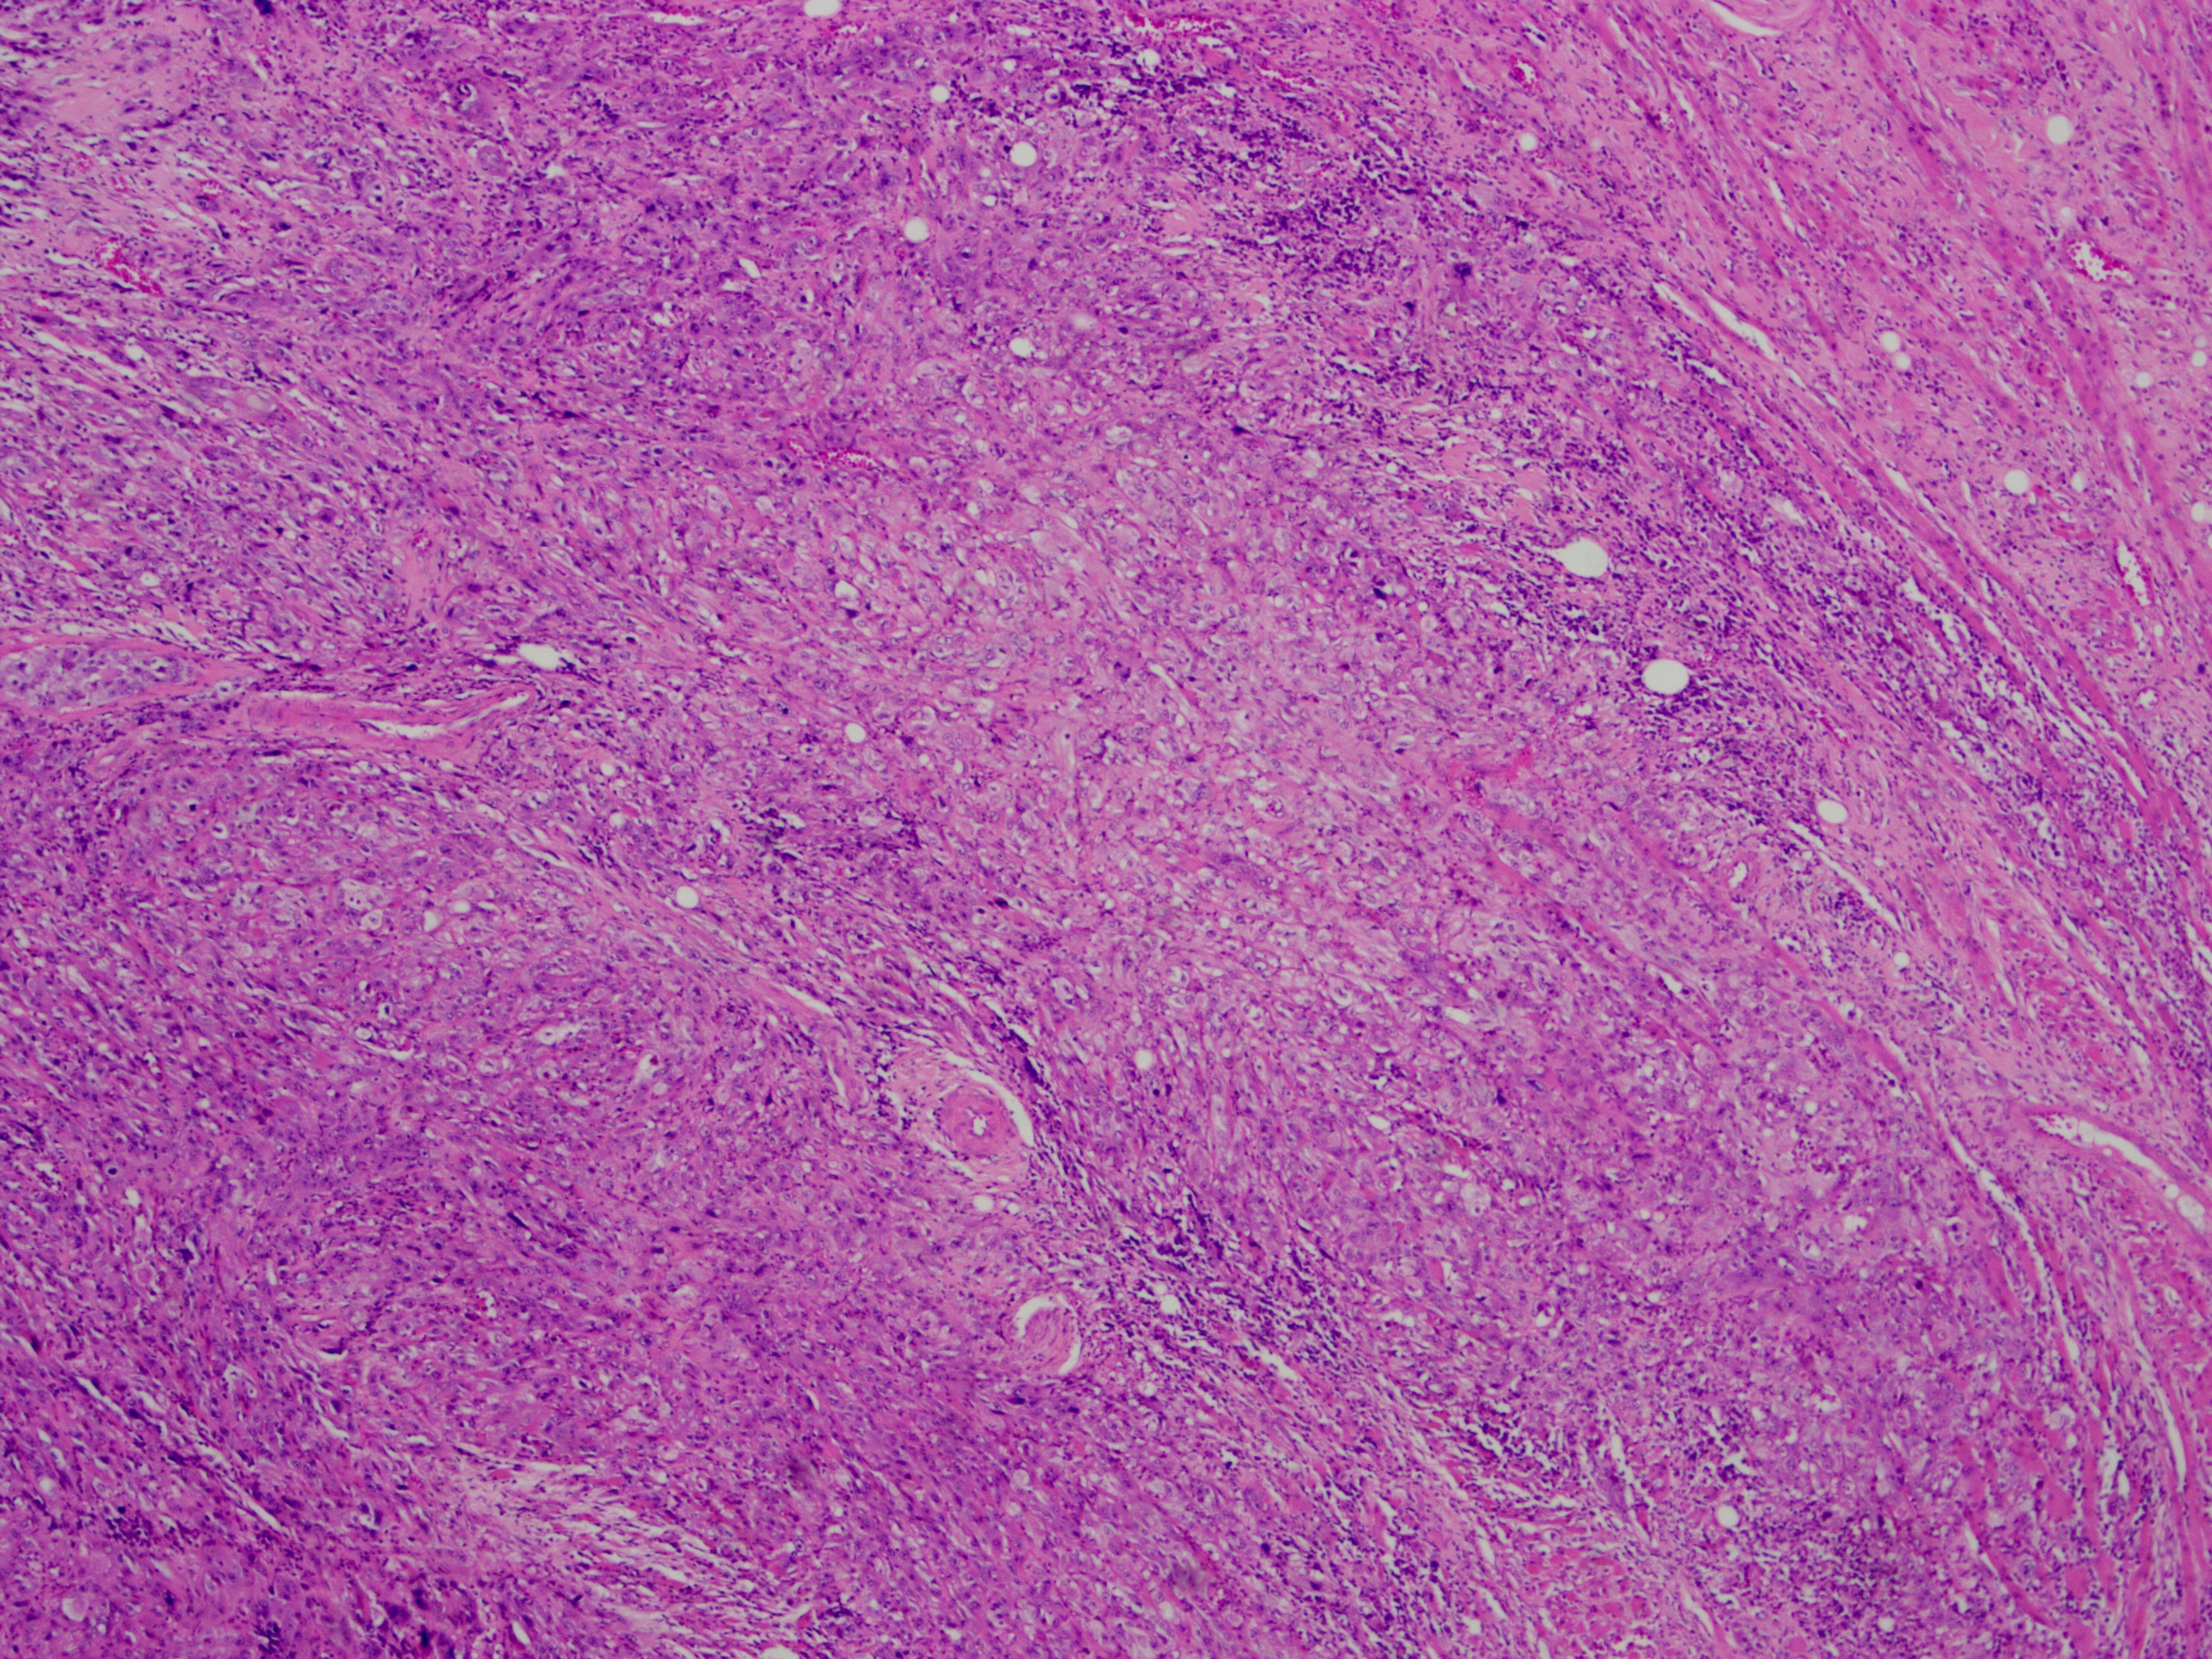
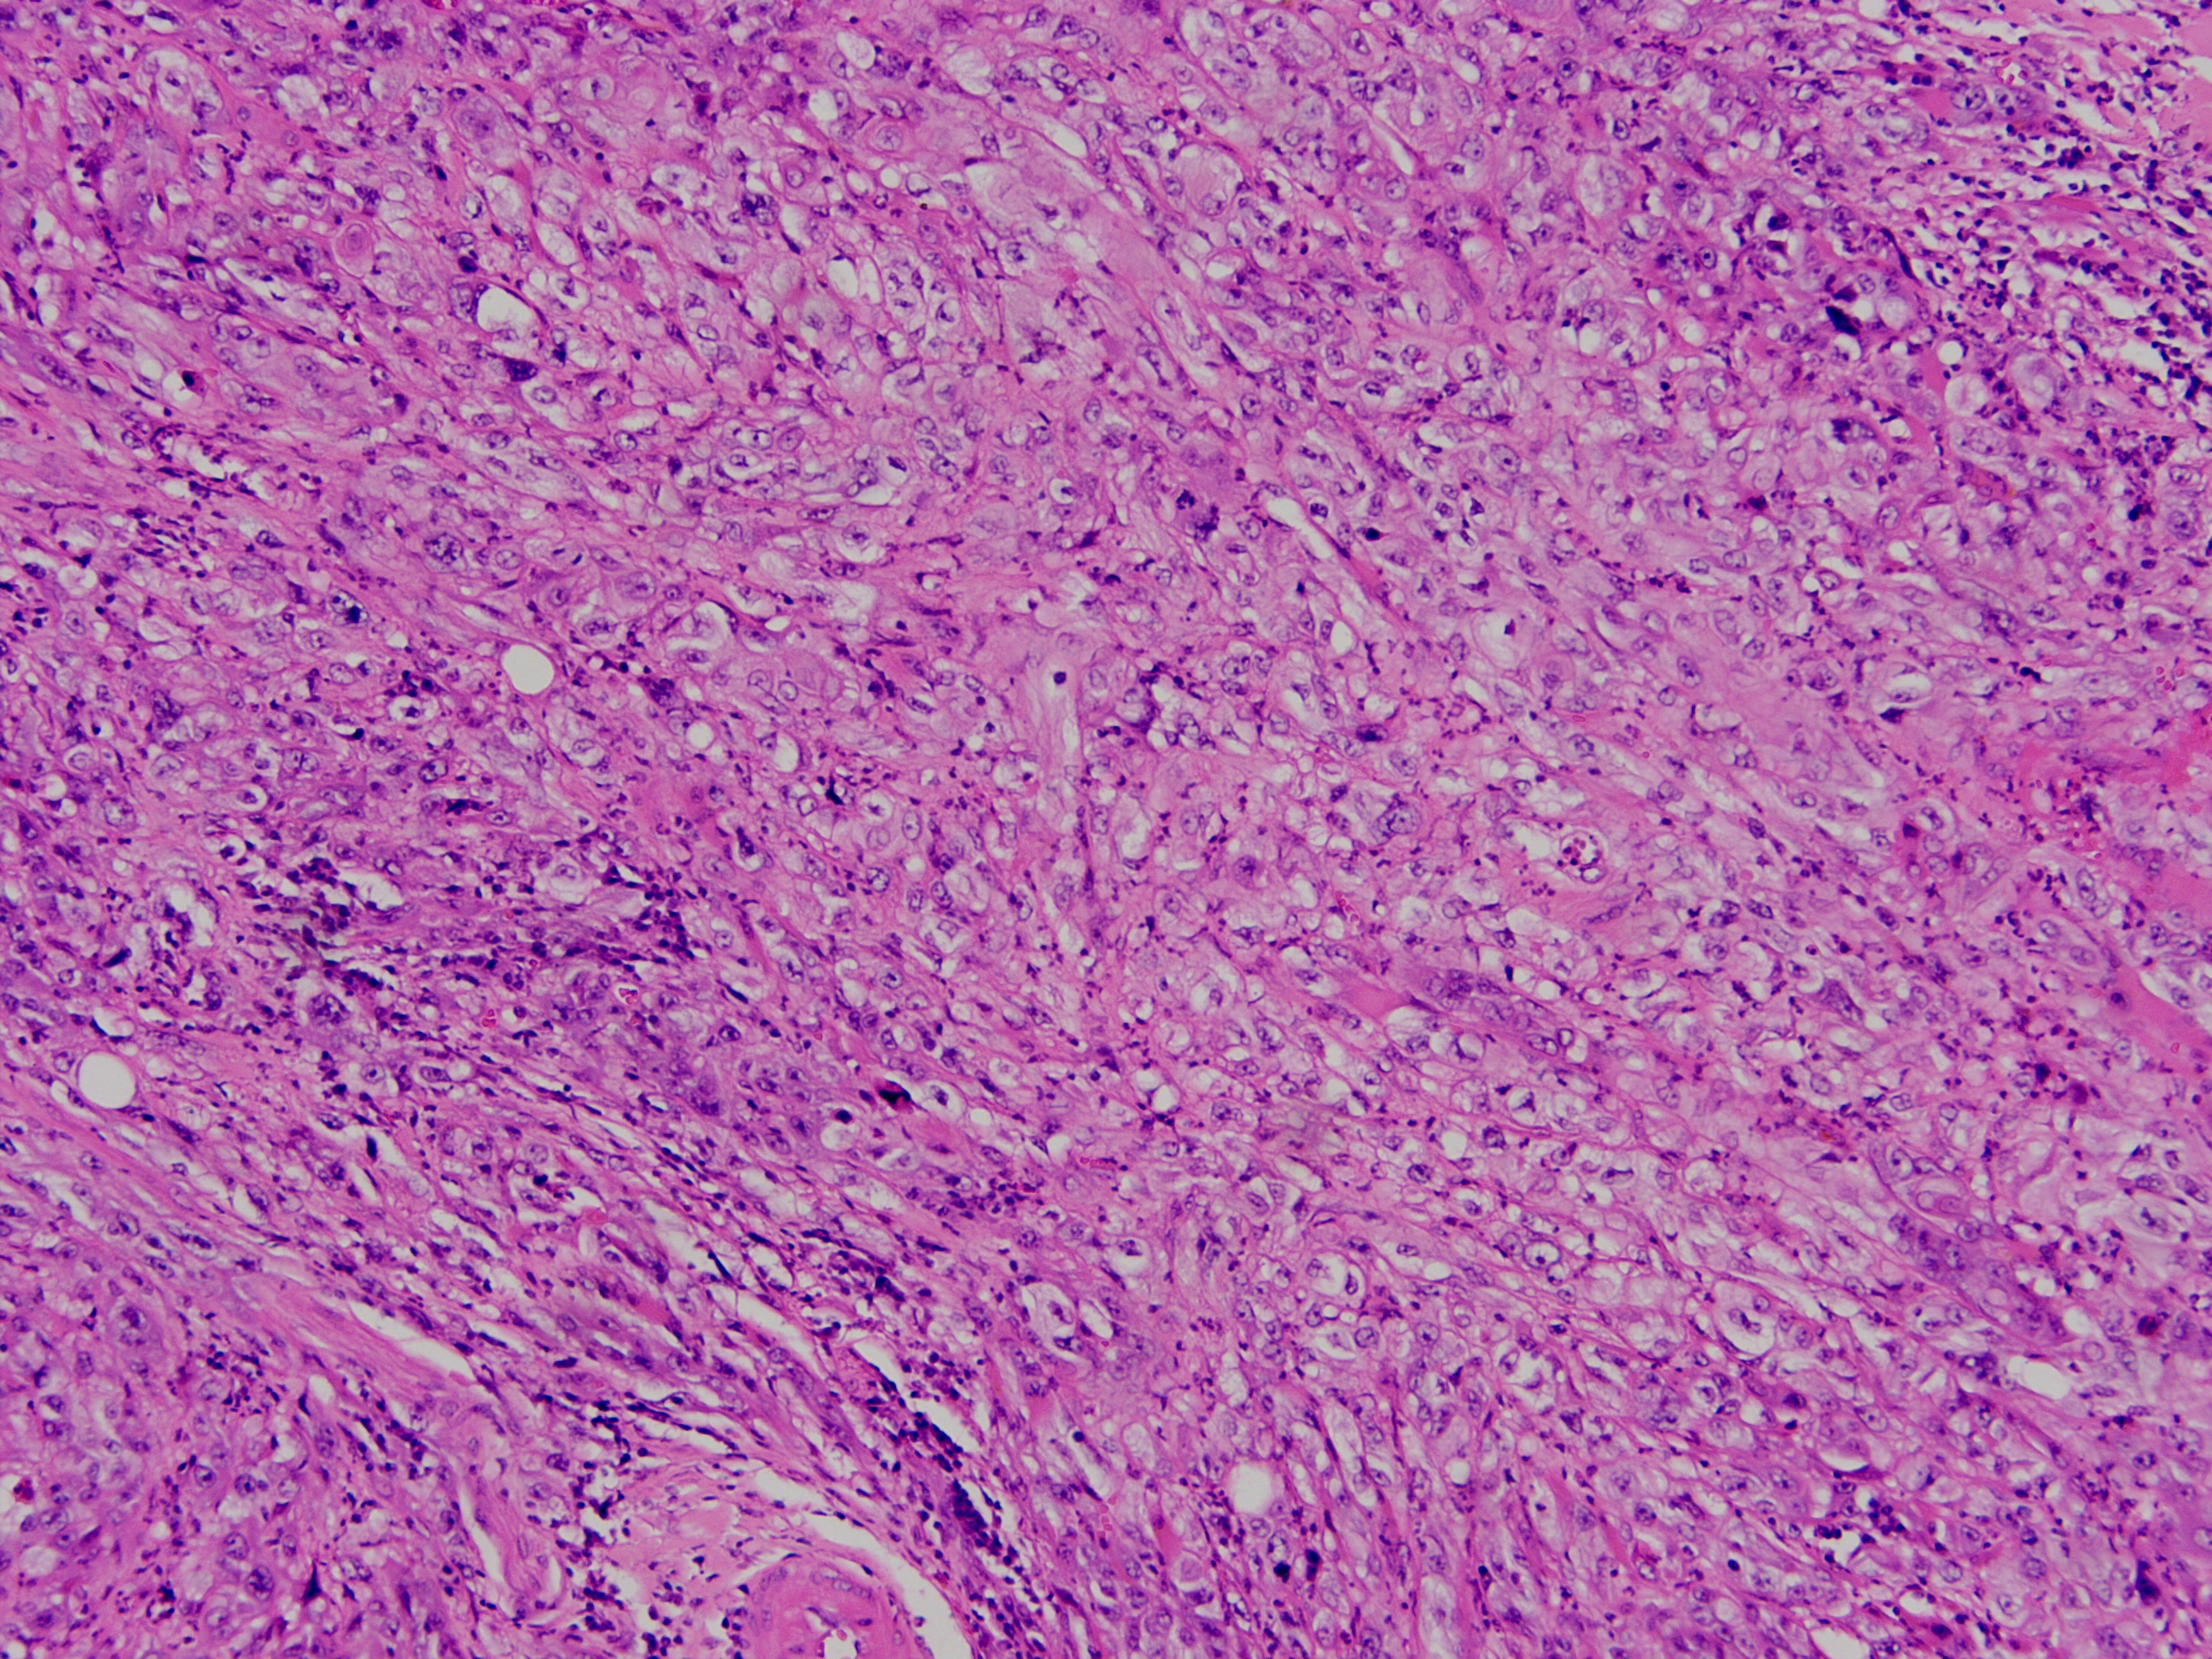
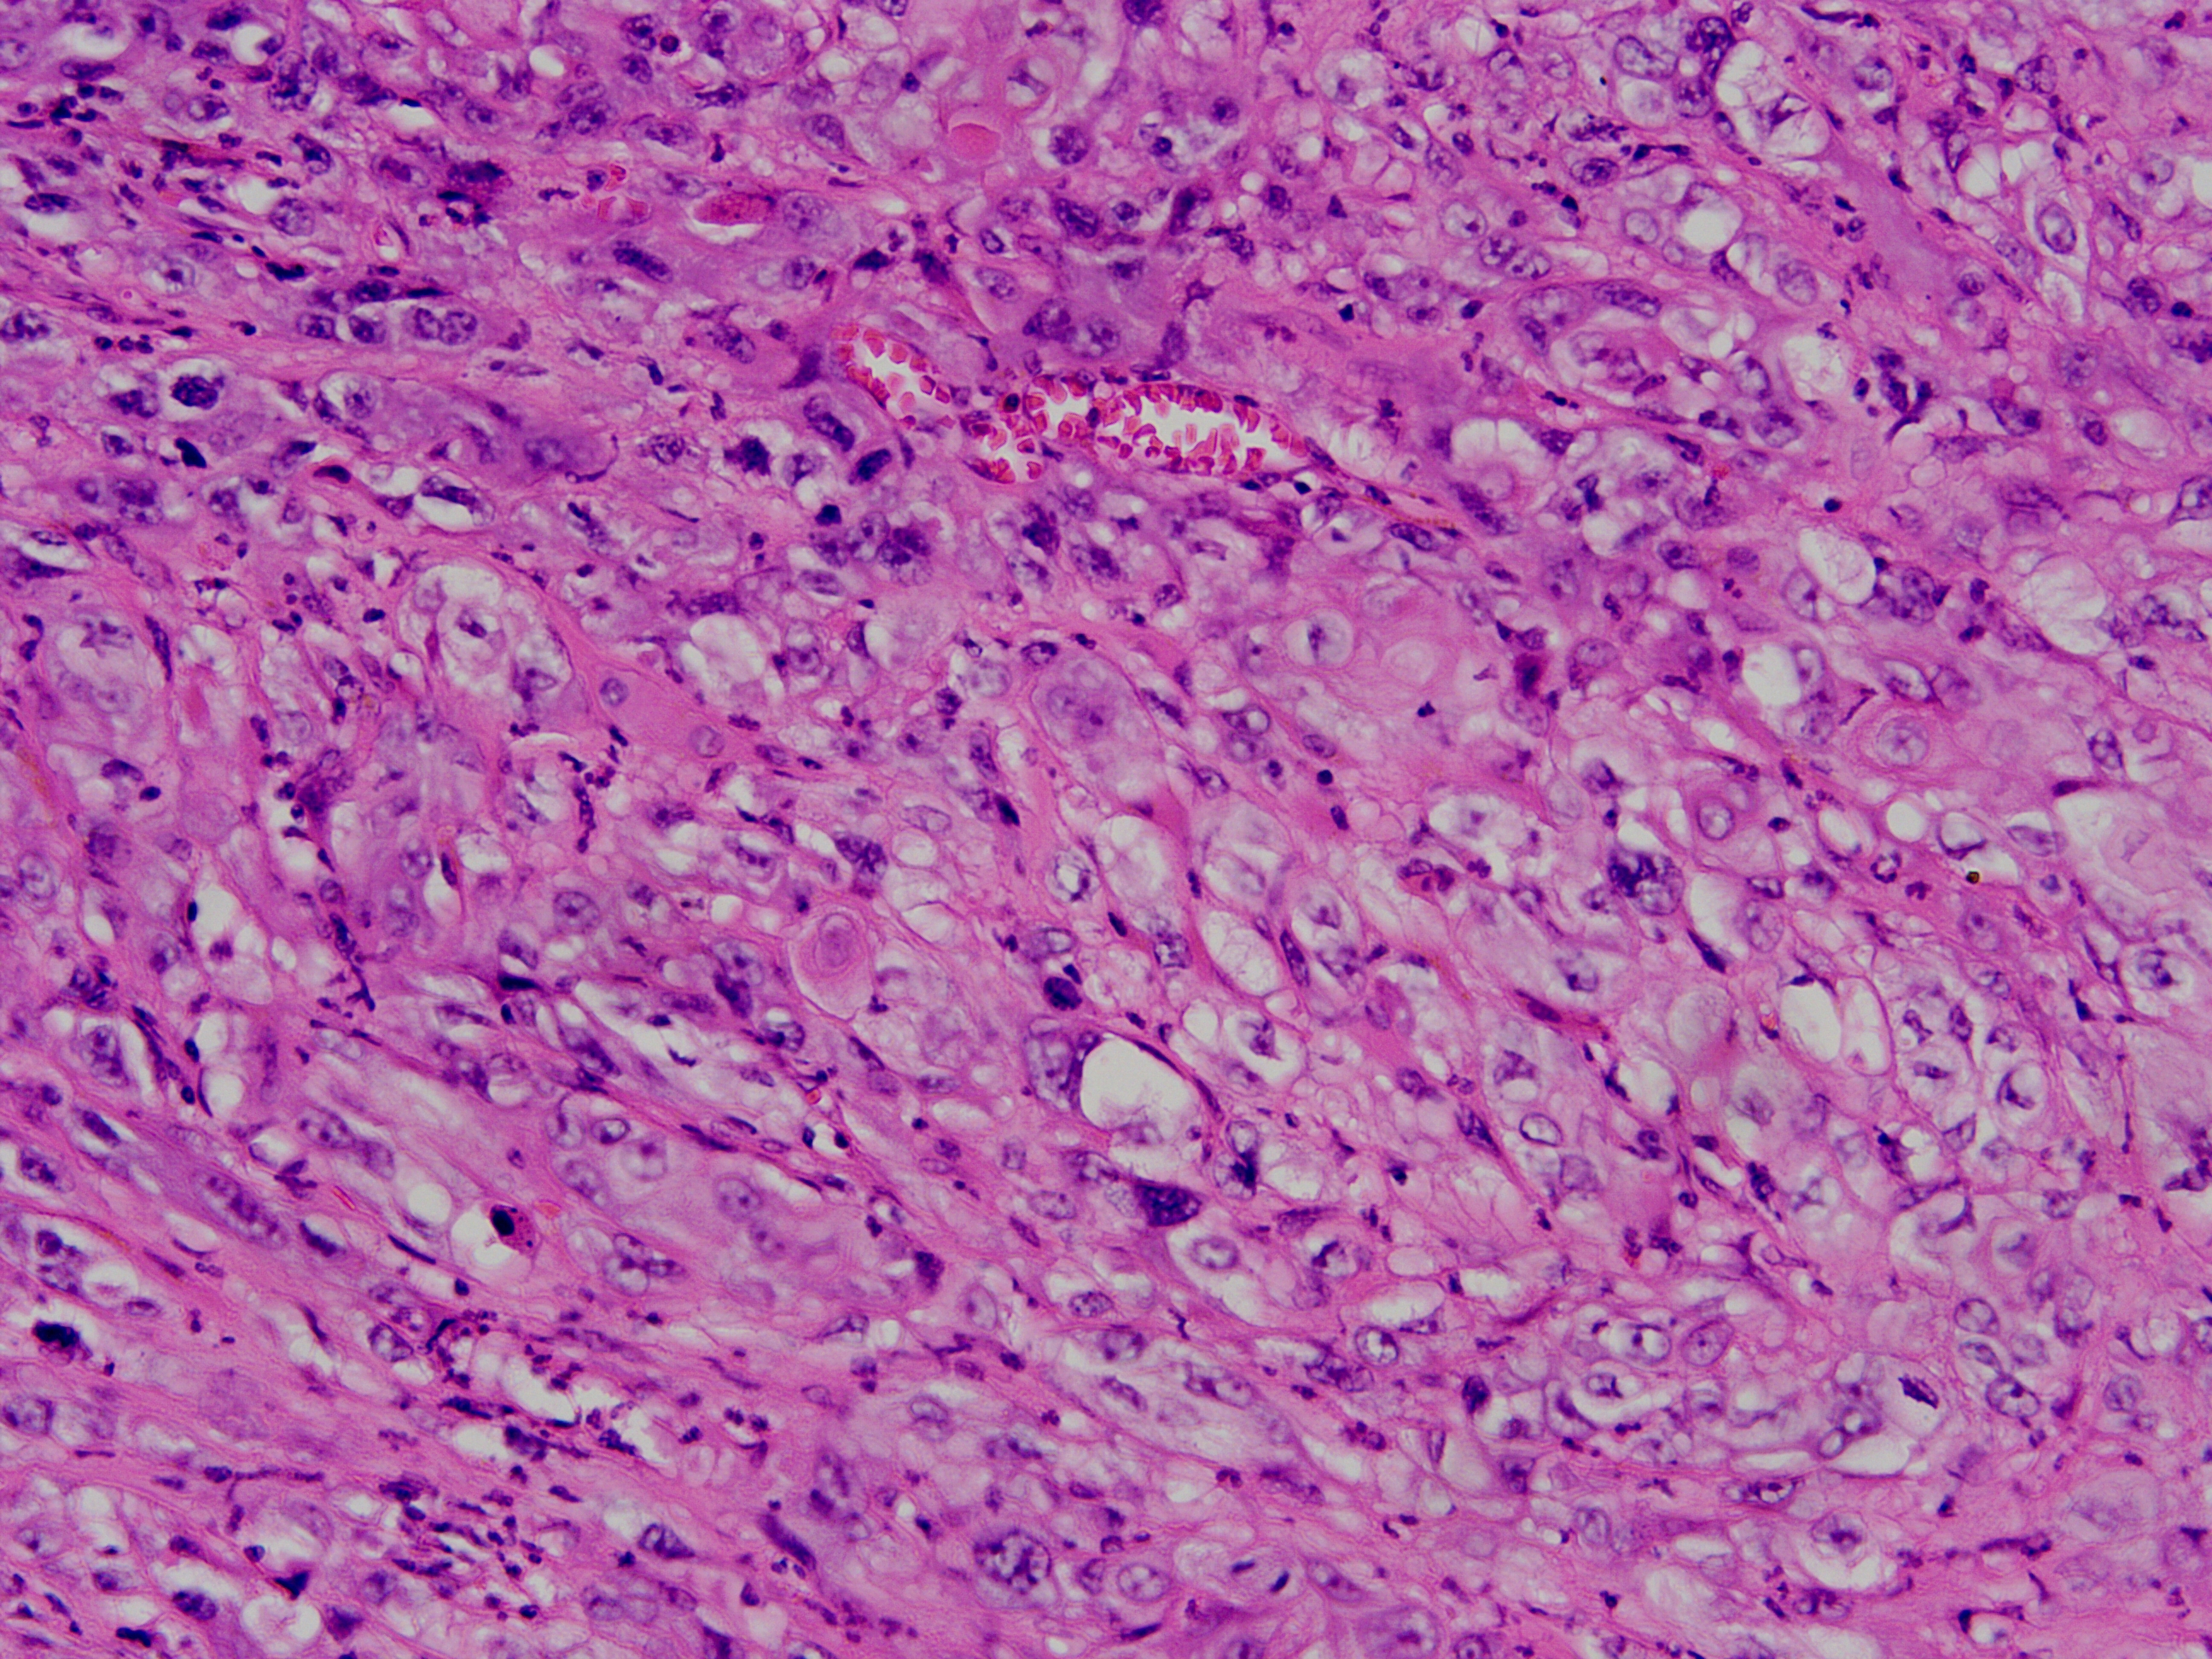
H&E-stained tissue from a patient who had surgery for a lesion of the tongue. The photos show the center of the lesion using 4x, 10x and 20x objectives, in that order.
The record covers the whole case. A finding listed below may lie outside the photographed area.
The recorded diagnosis is poorly differentiated squamous cell carcinoma of the tongue. There is no record of vascular invasion, perineural invasion or regional lymph node metastasis. The resection margin was recorded as clear of tumor.